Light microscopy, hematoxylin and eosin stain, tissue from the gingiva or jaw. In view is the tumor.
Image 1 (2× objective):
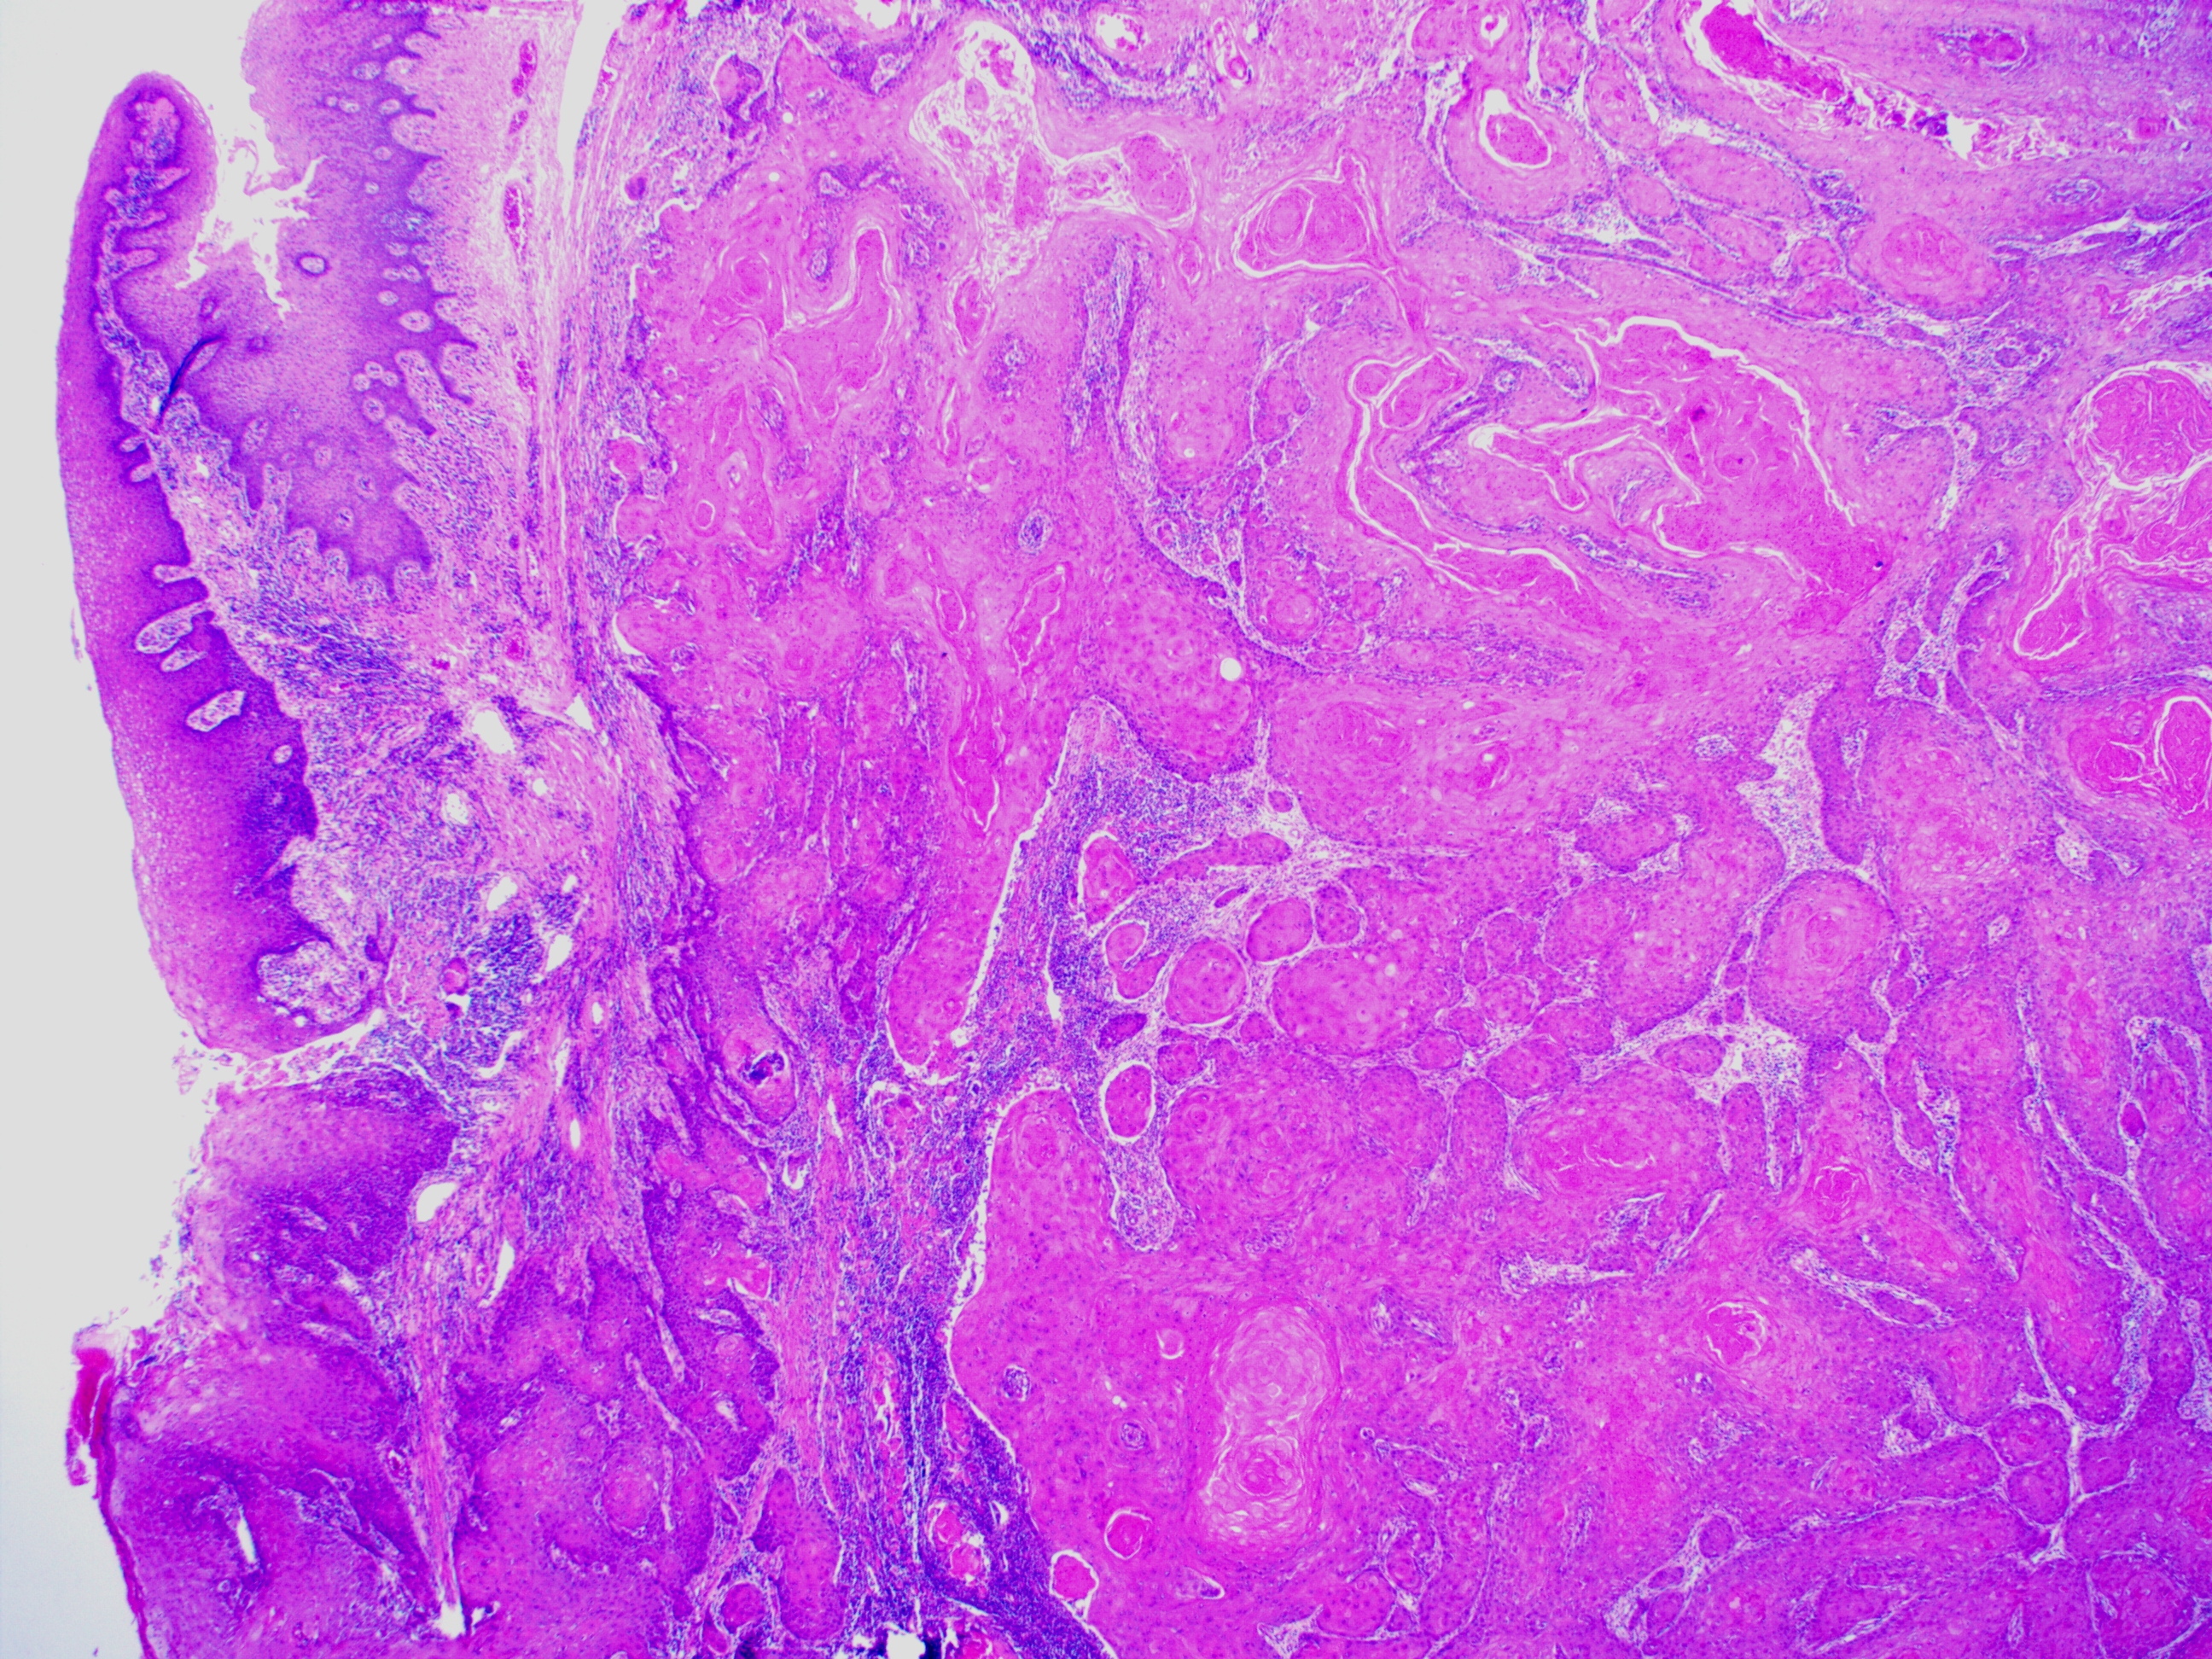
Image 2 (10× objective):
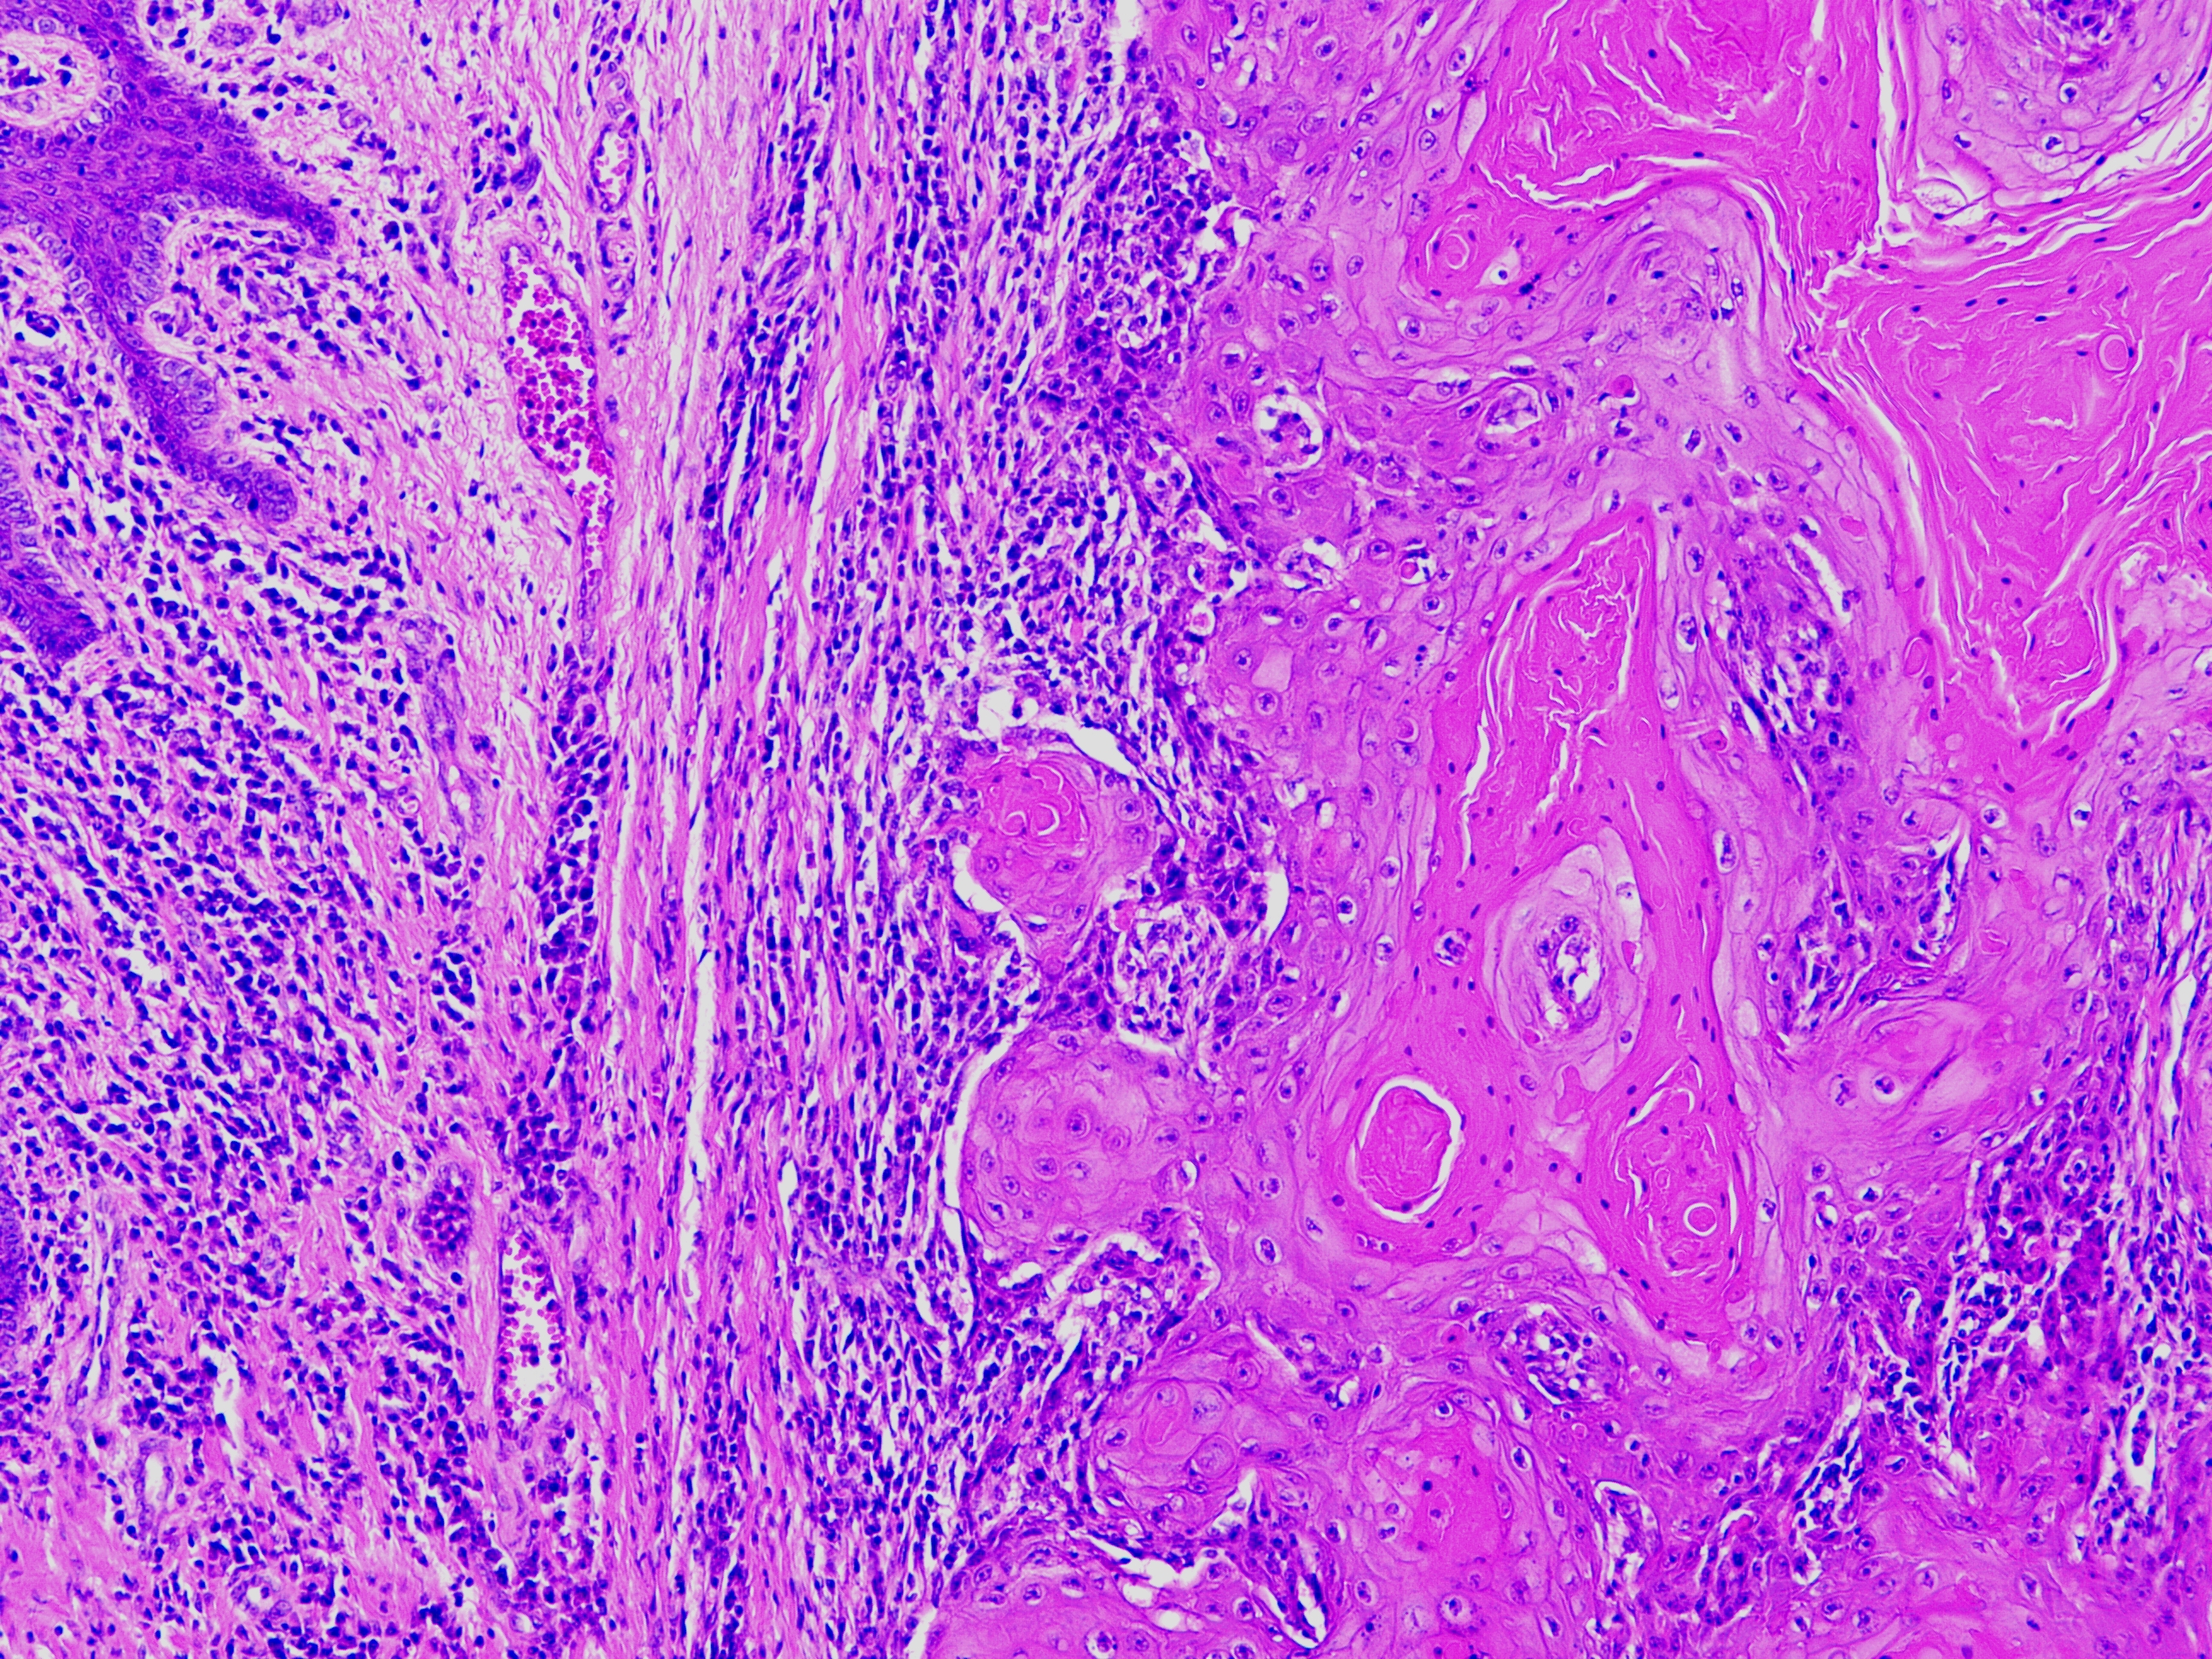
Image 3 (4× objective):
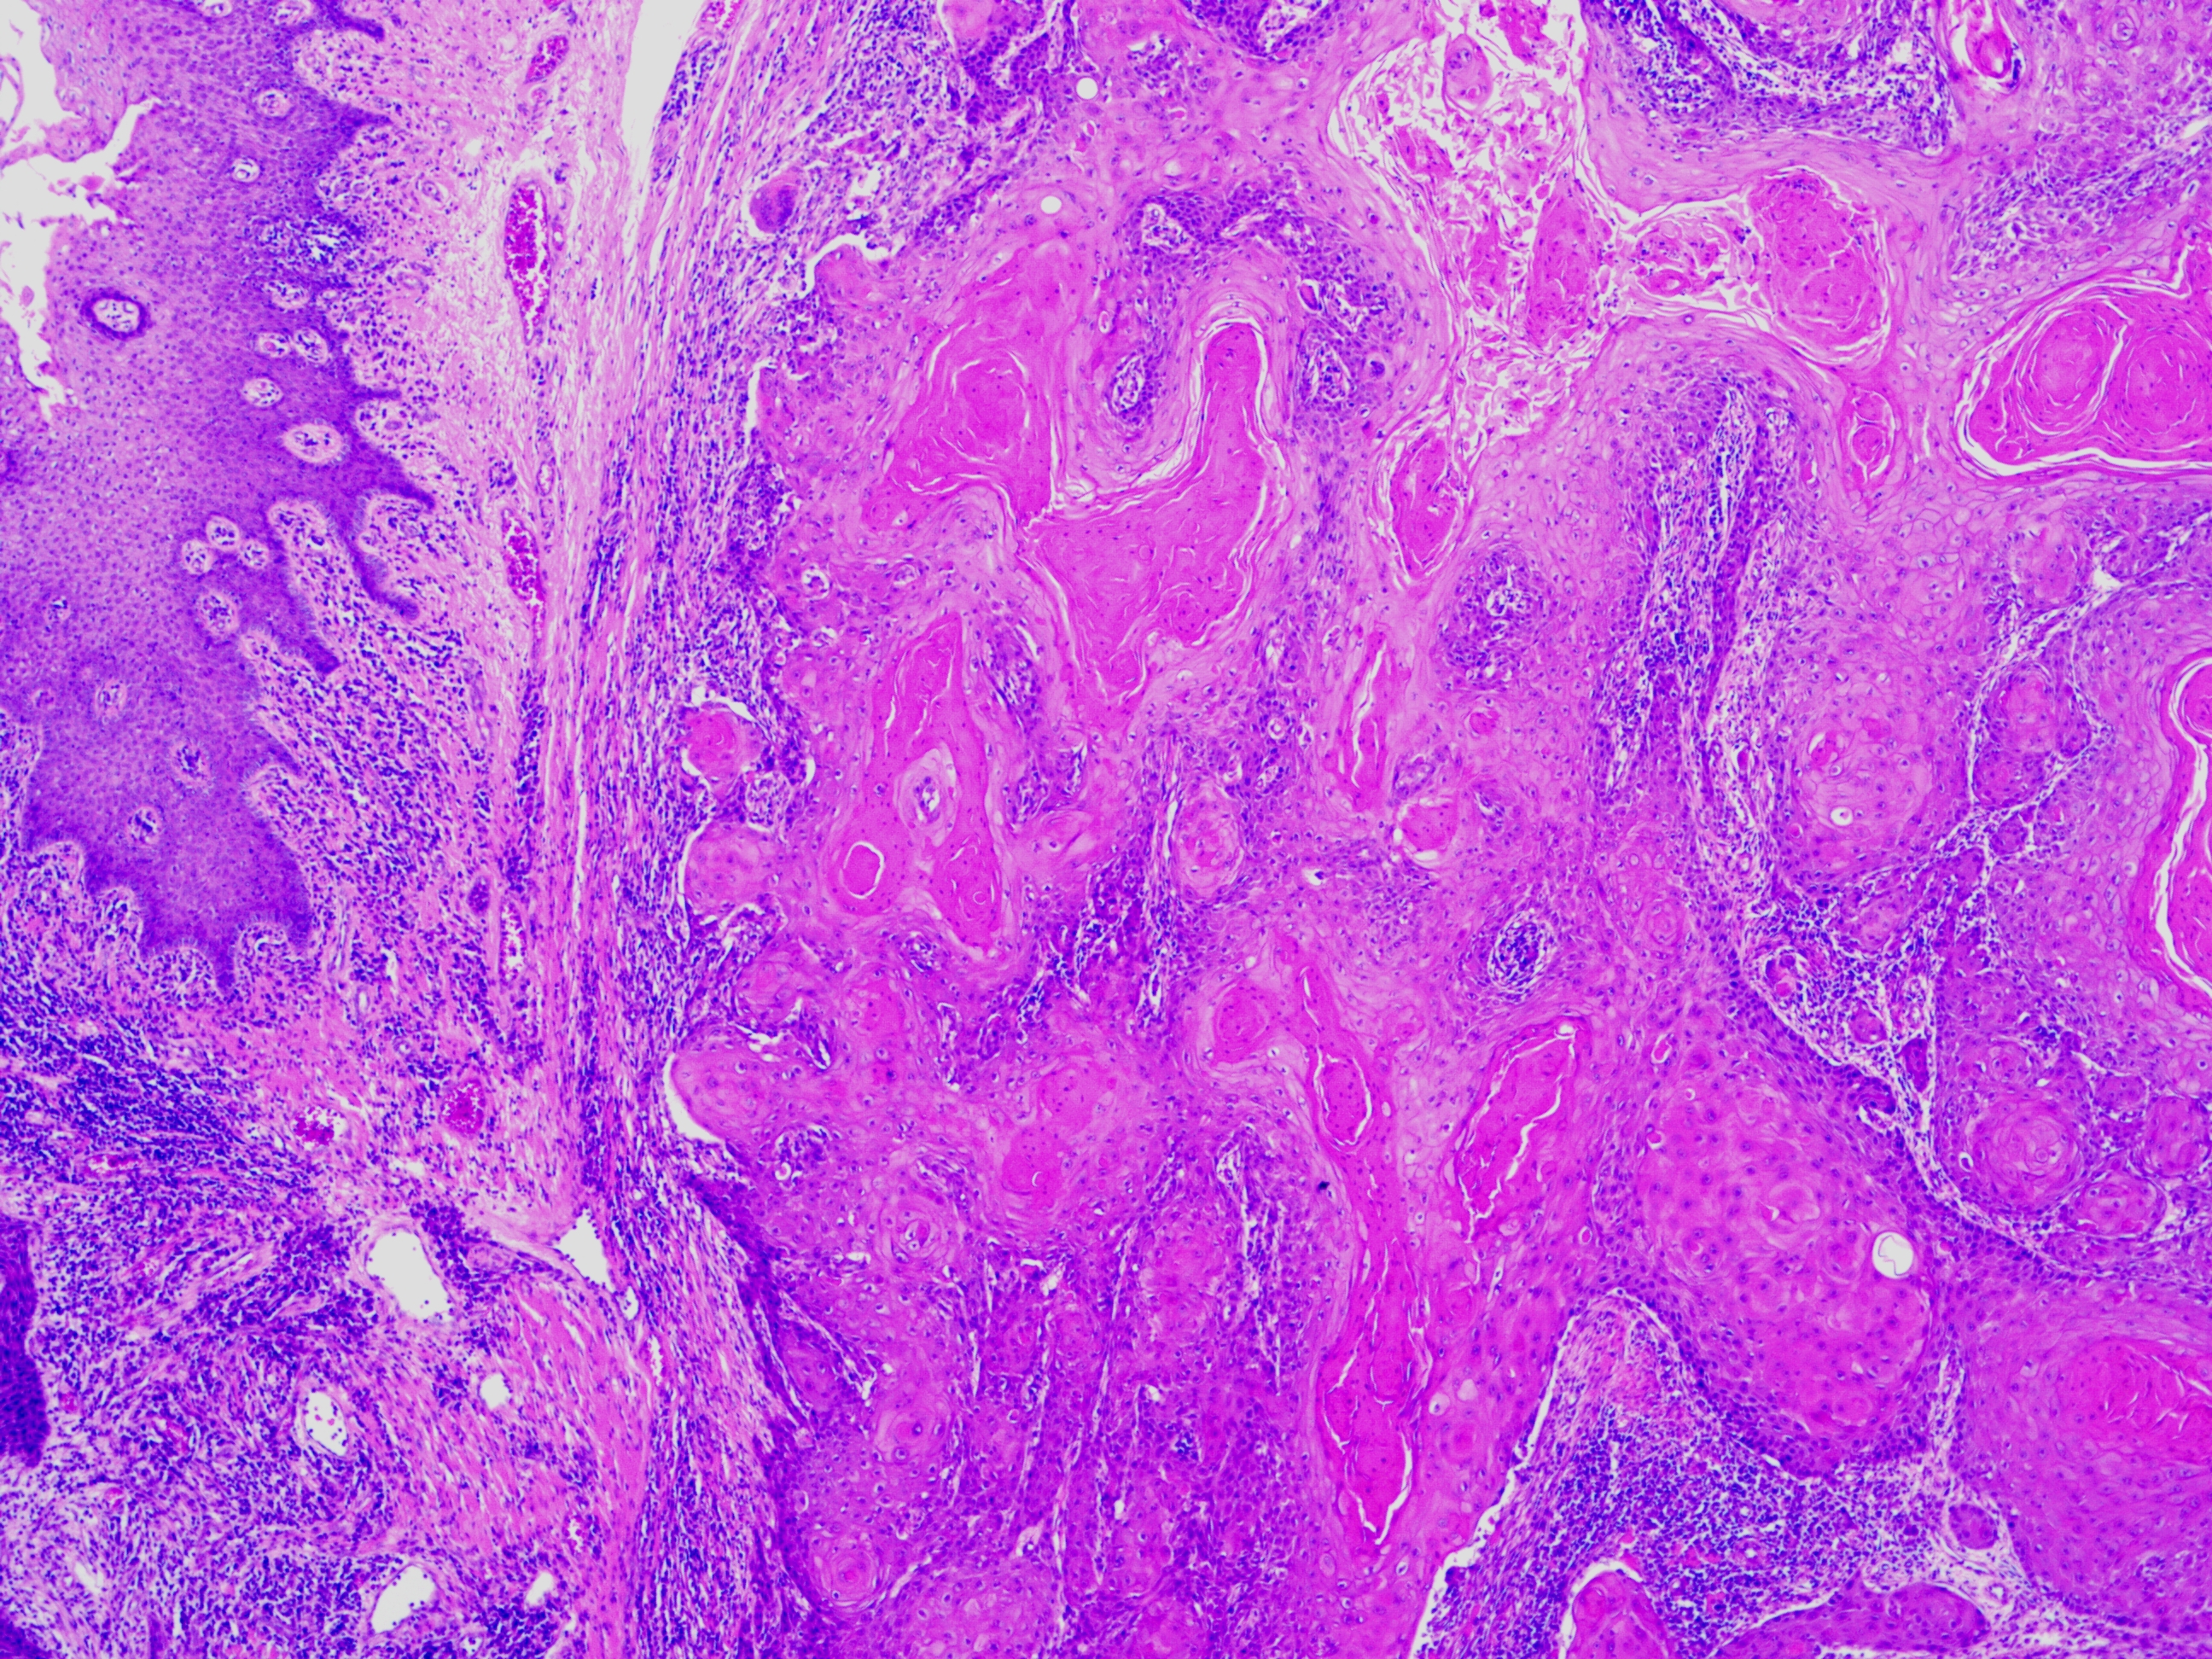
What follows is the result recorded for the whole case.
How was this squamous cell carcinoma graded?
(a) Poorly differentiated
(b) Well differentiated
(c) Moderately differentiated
Moderately differentiated (option c).